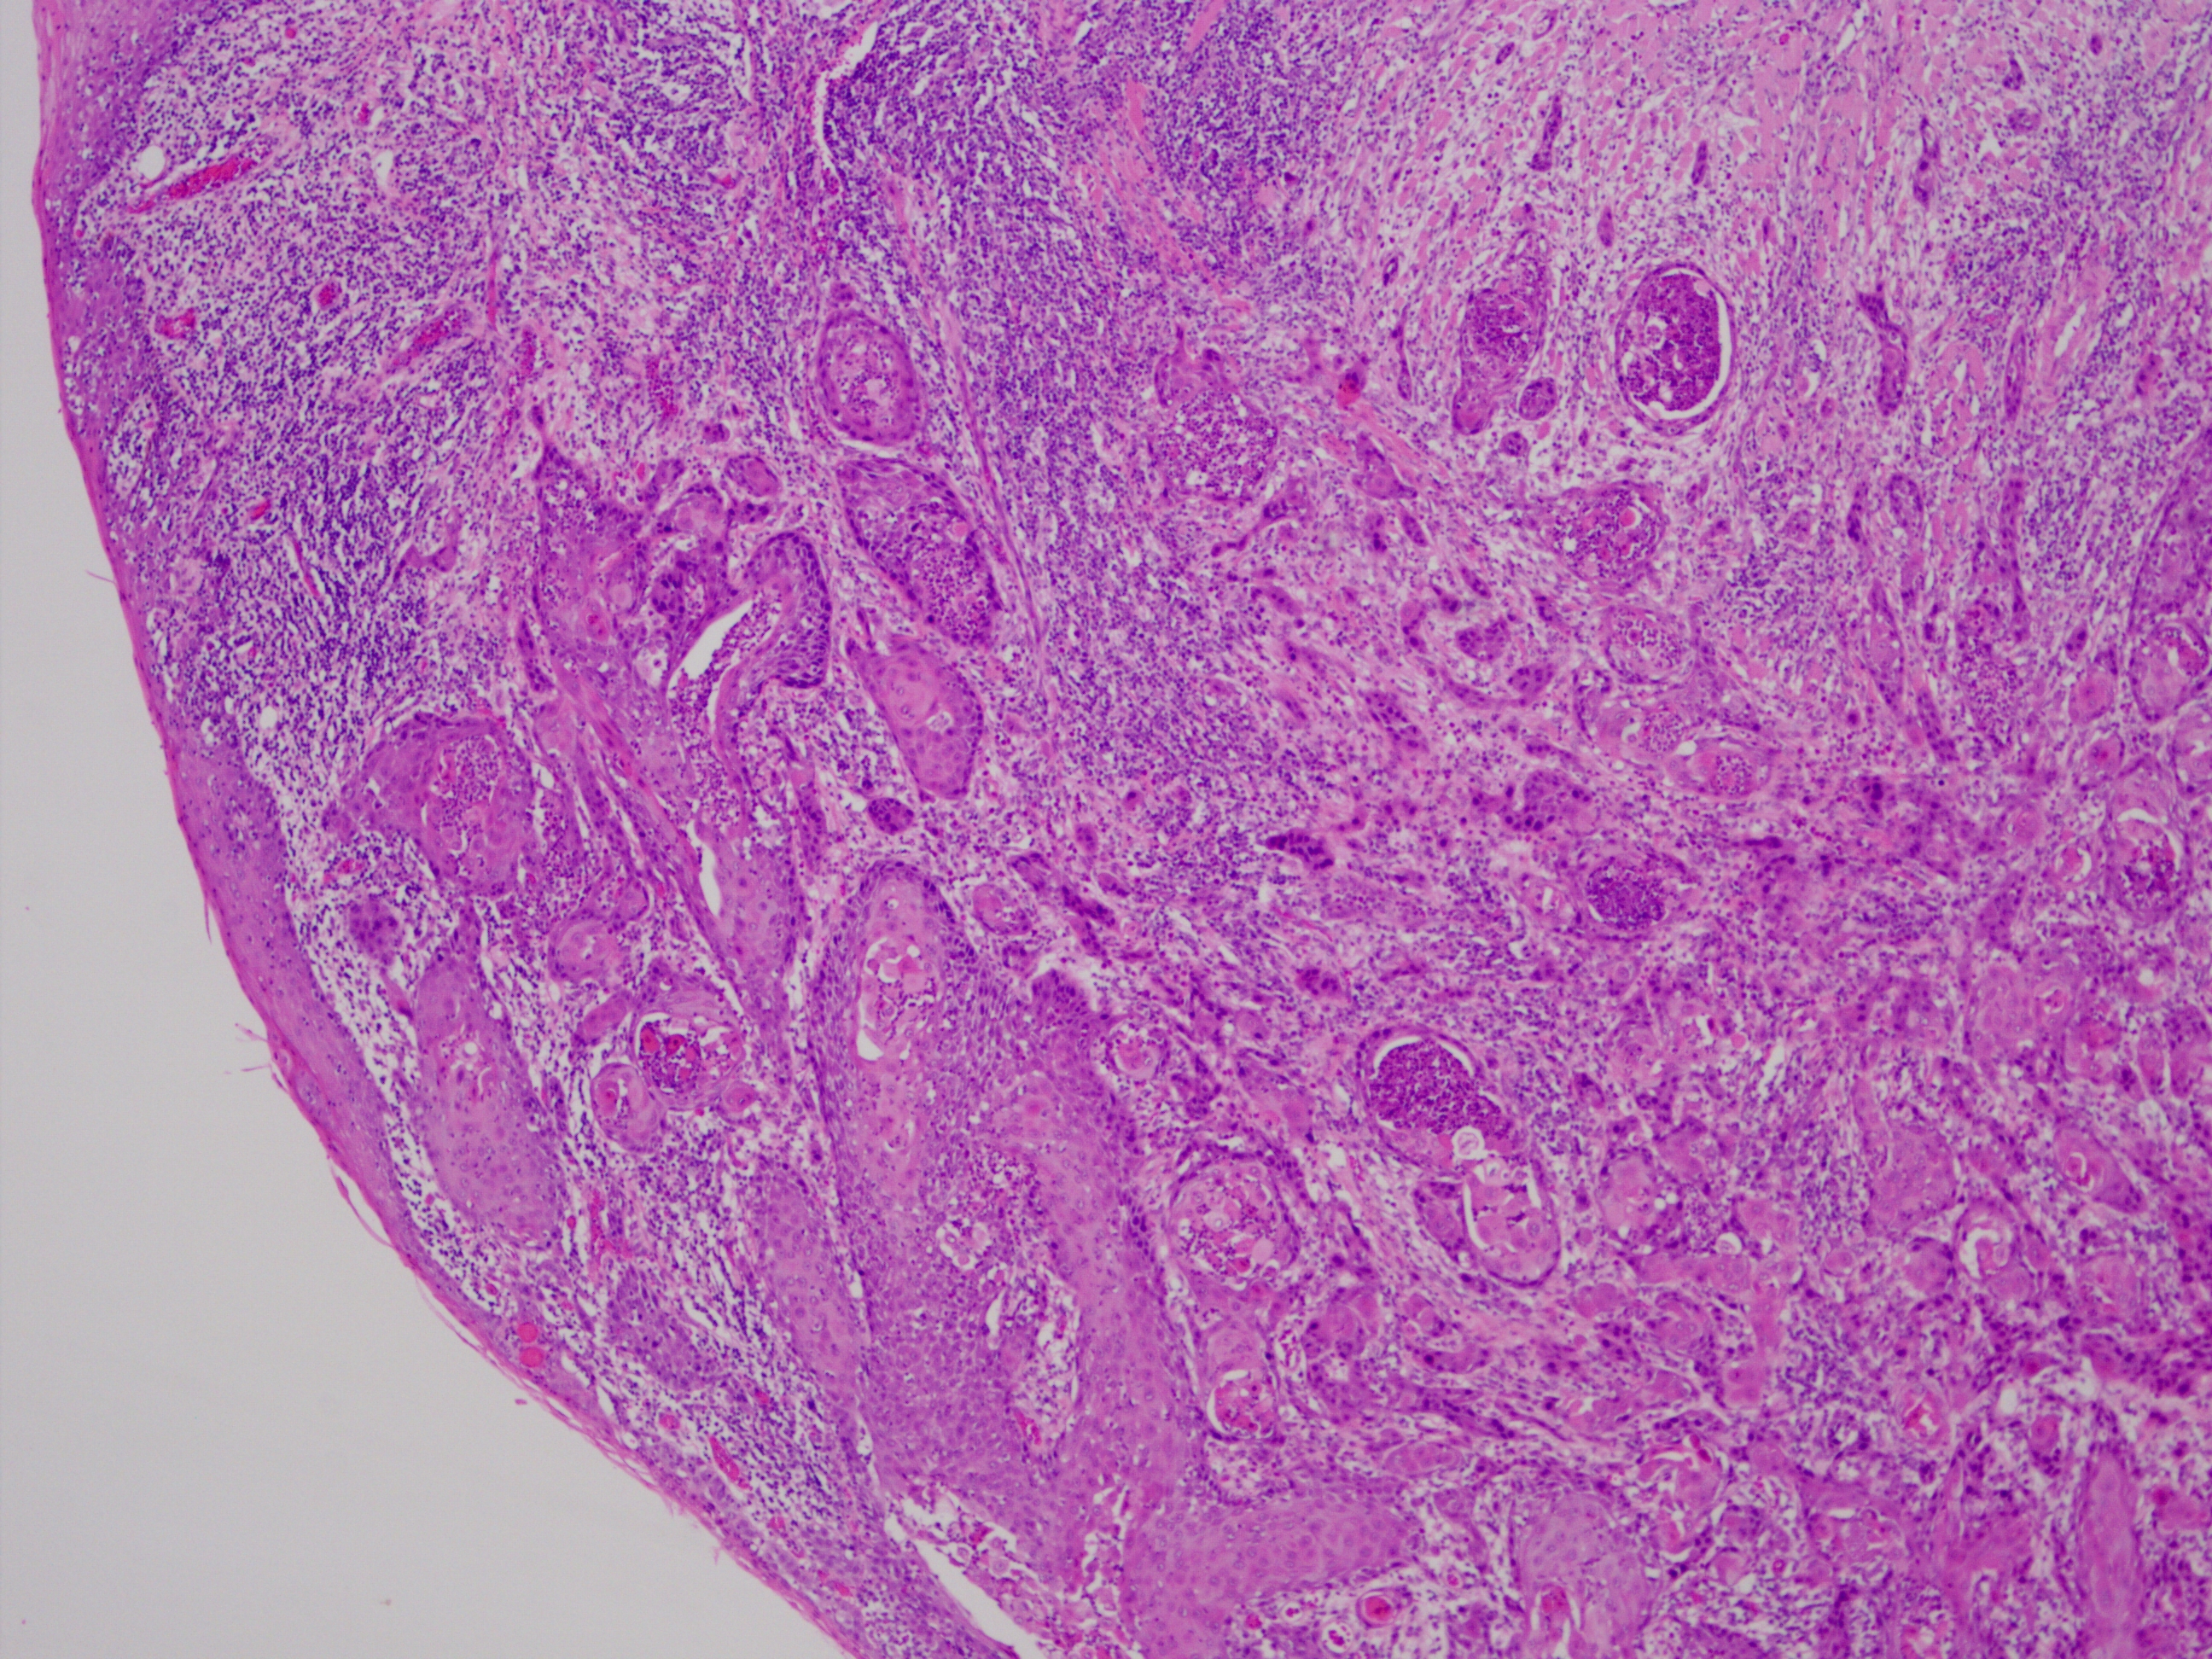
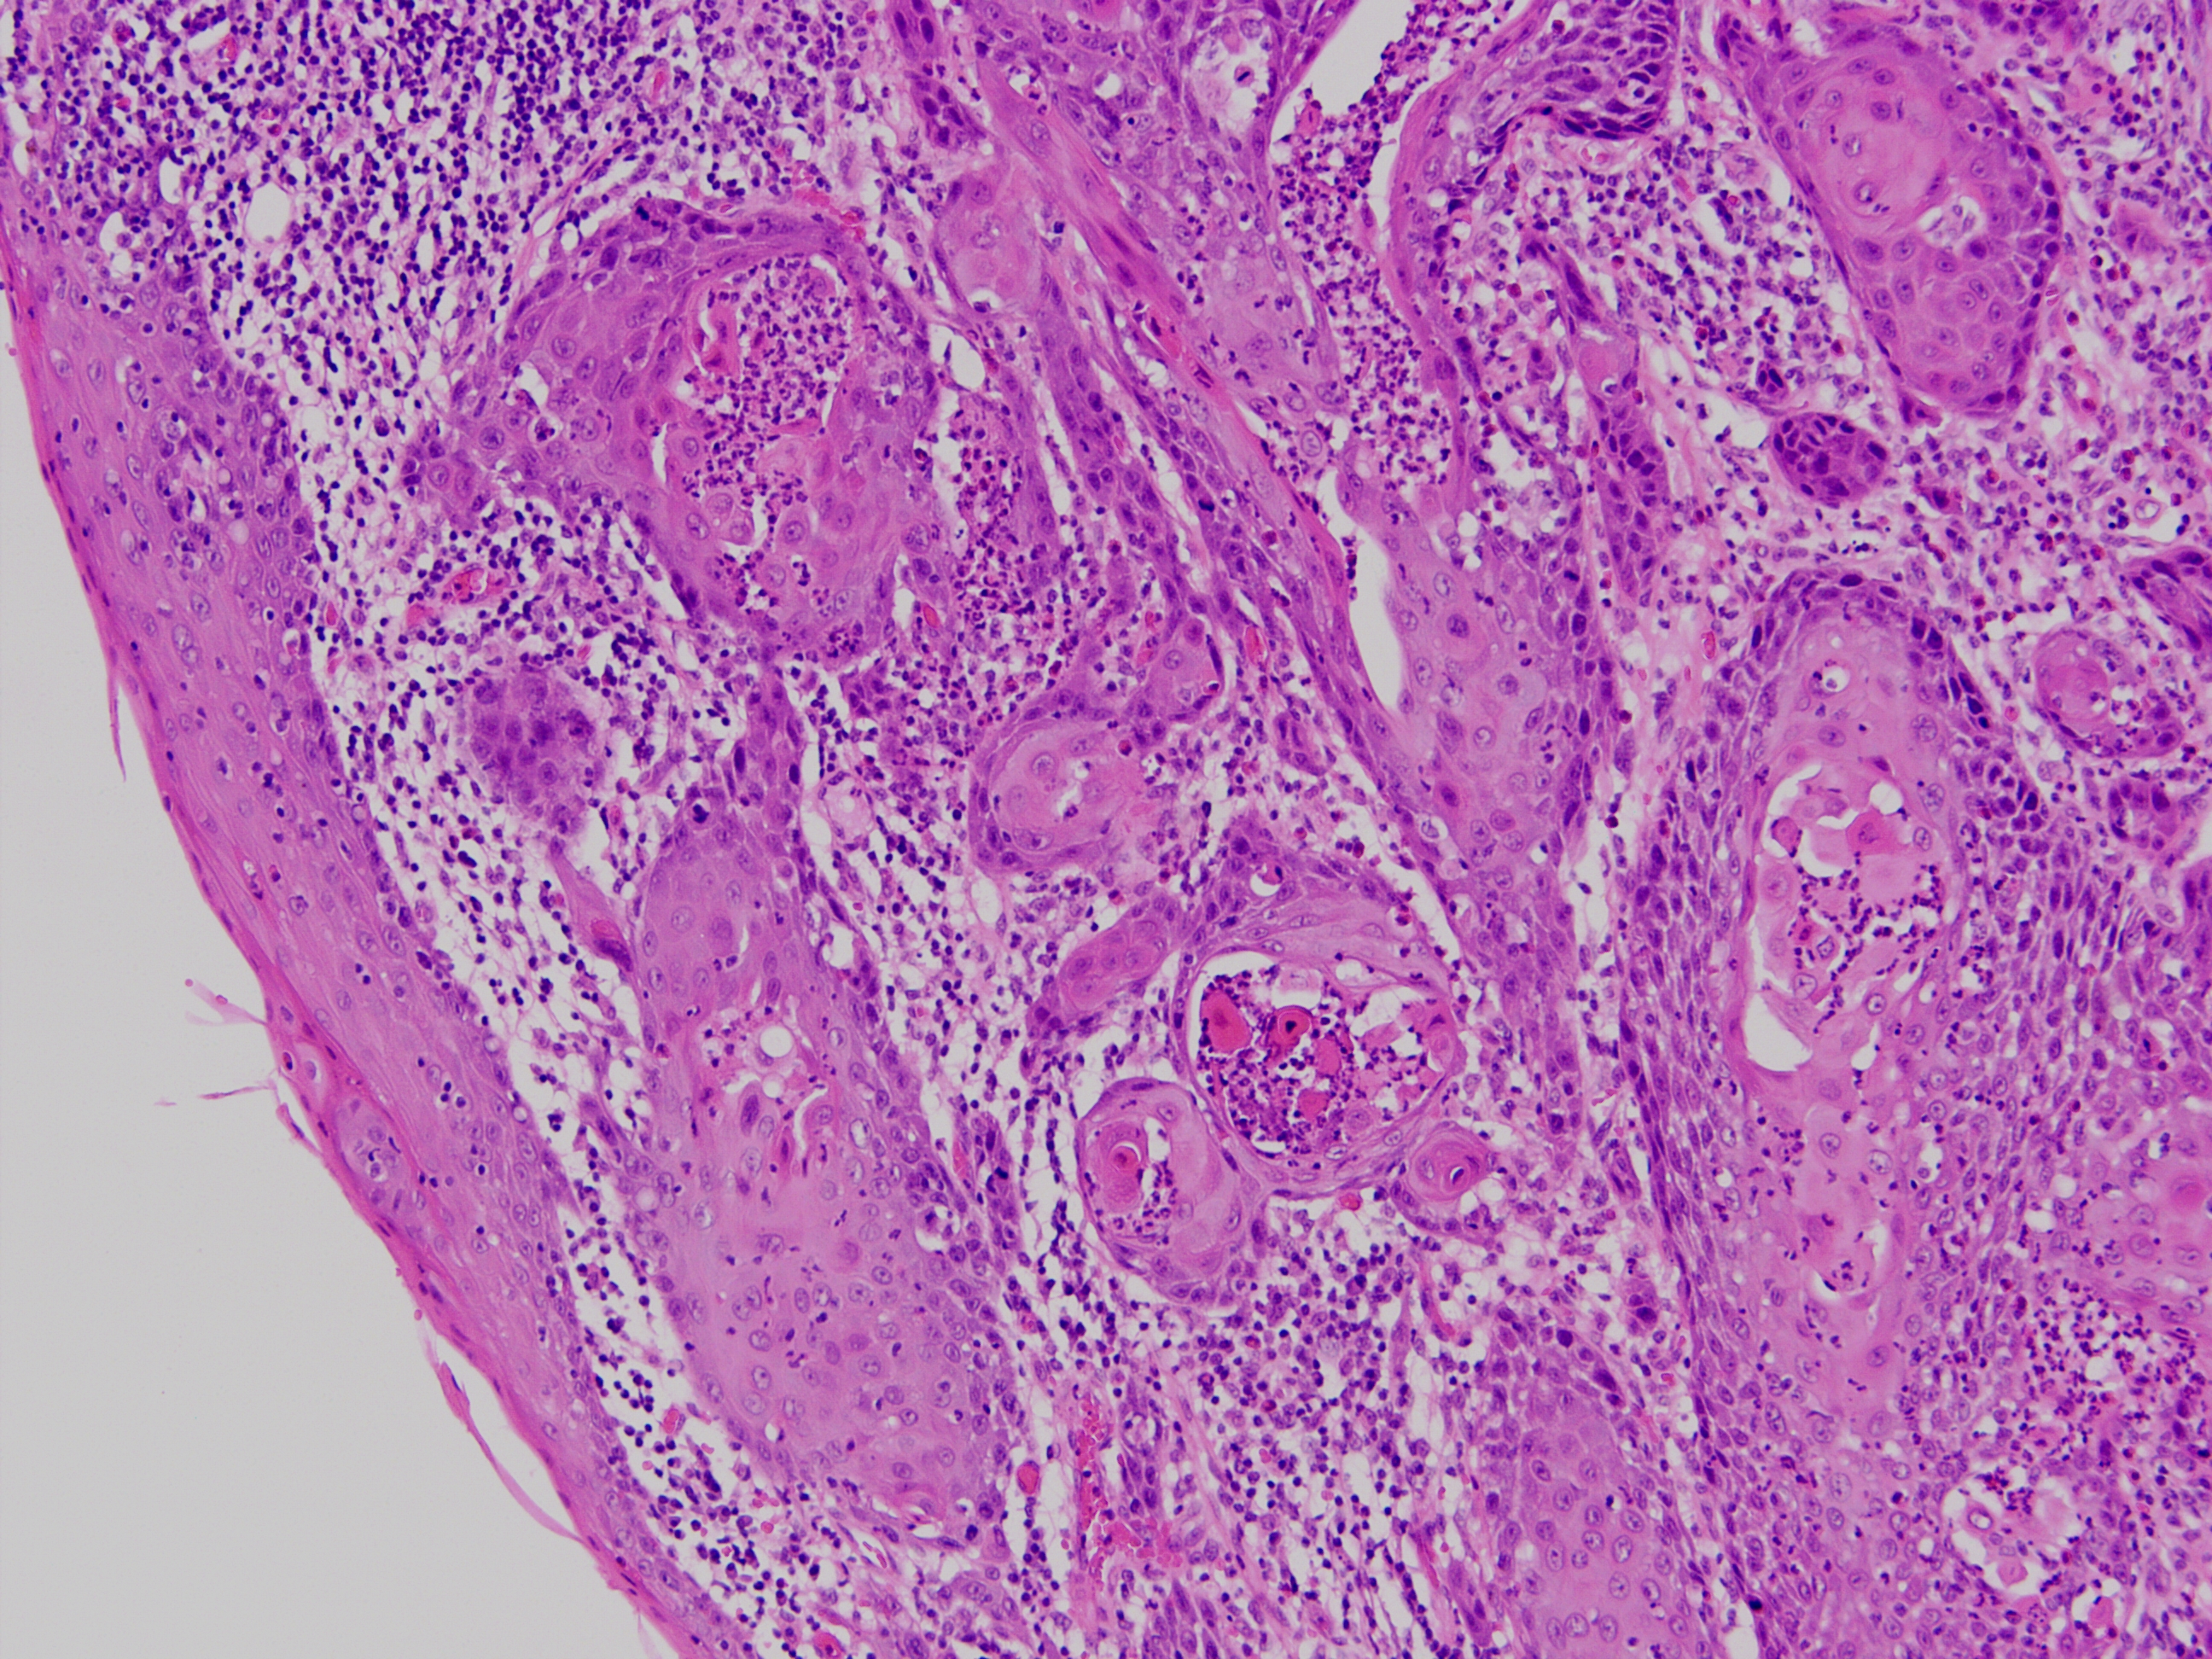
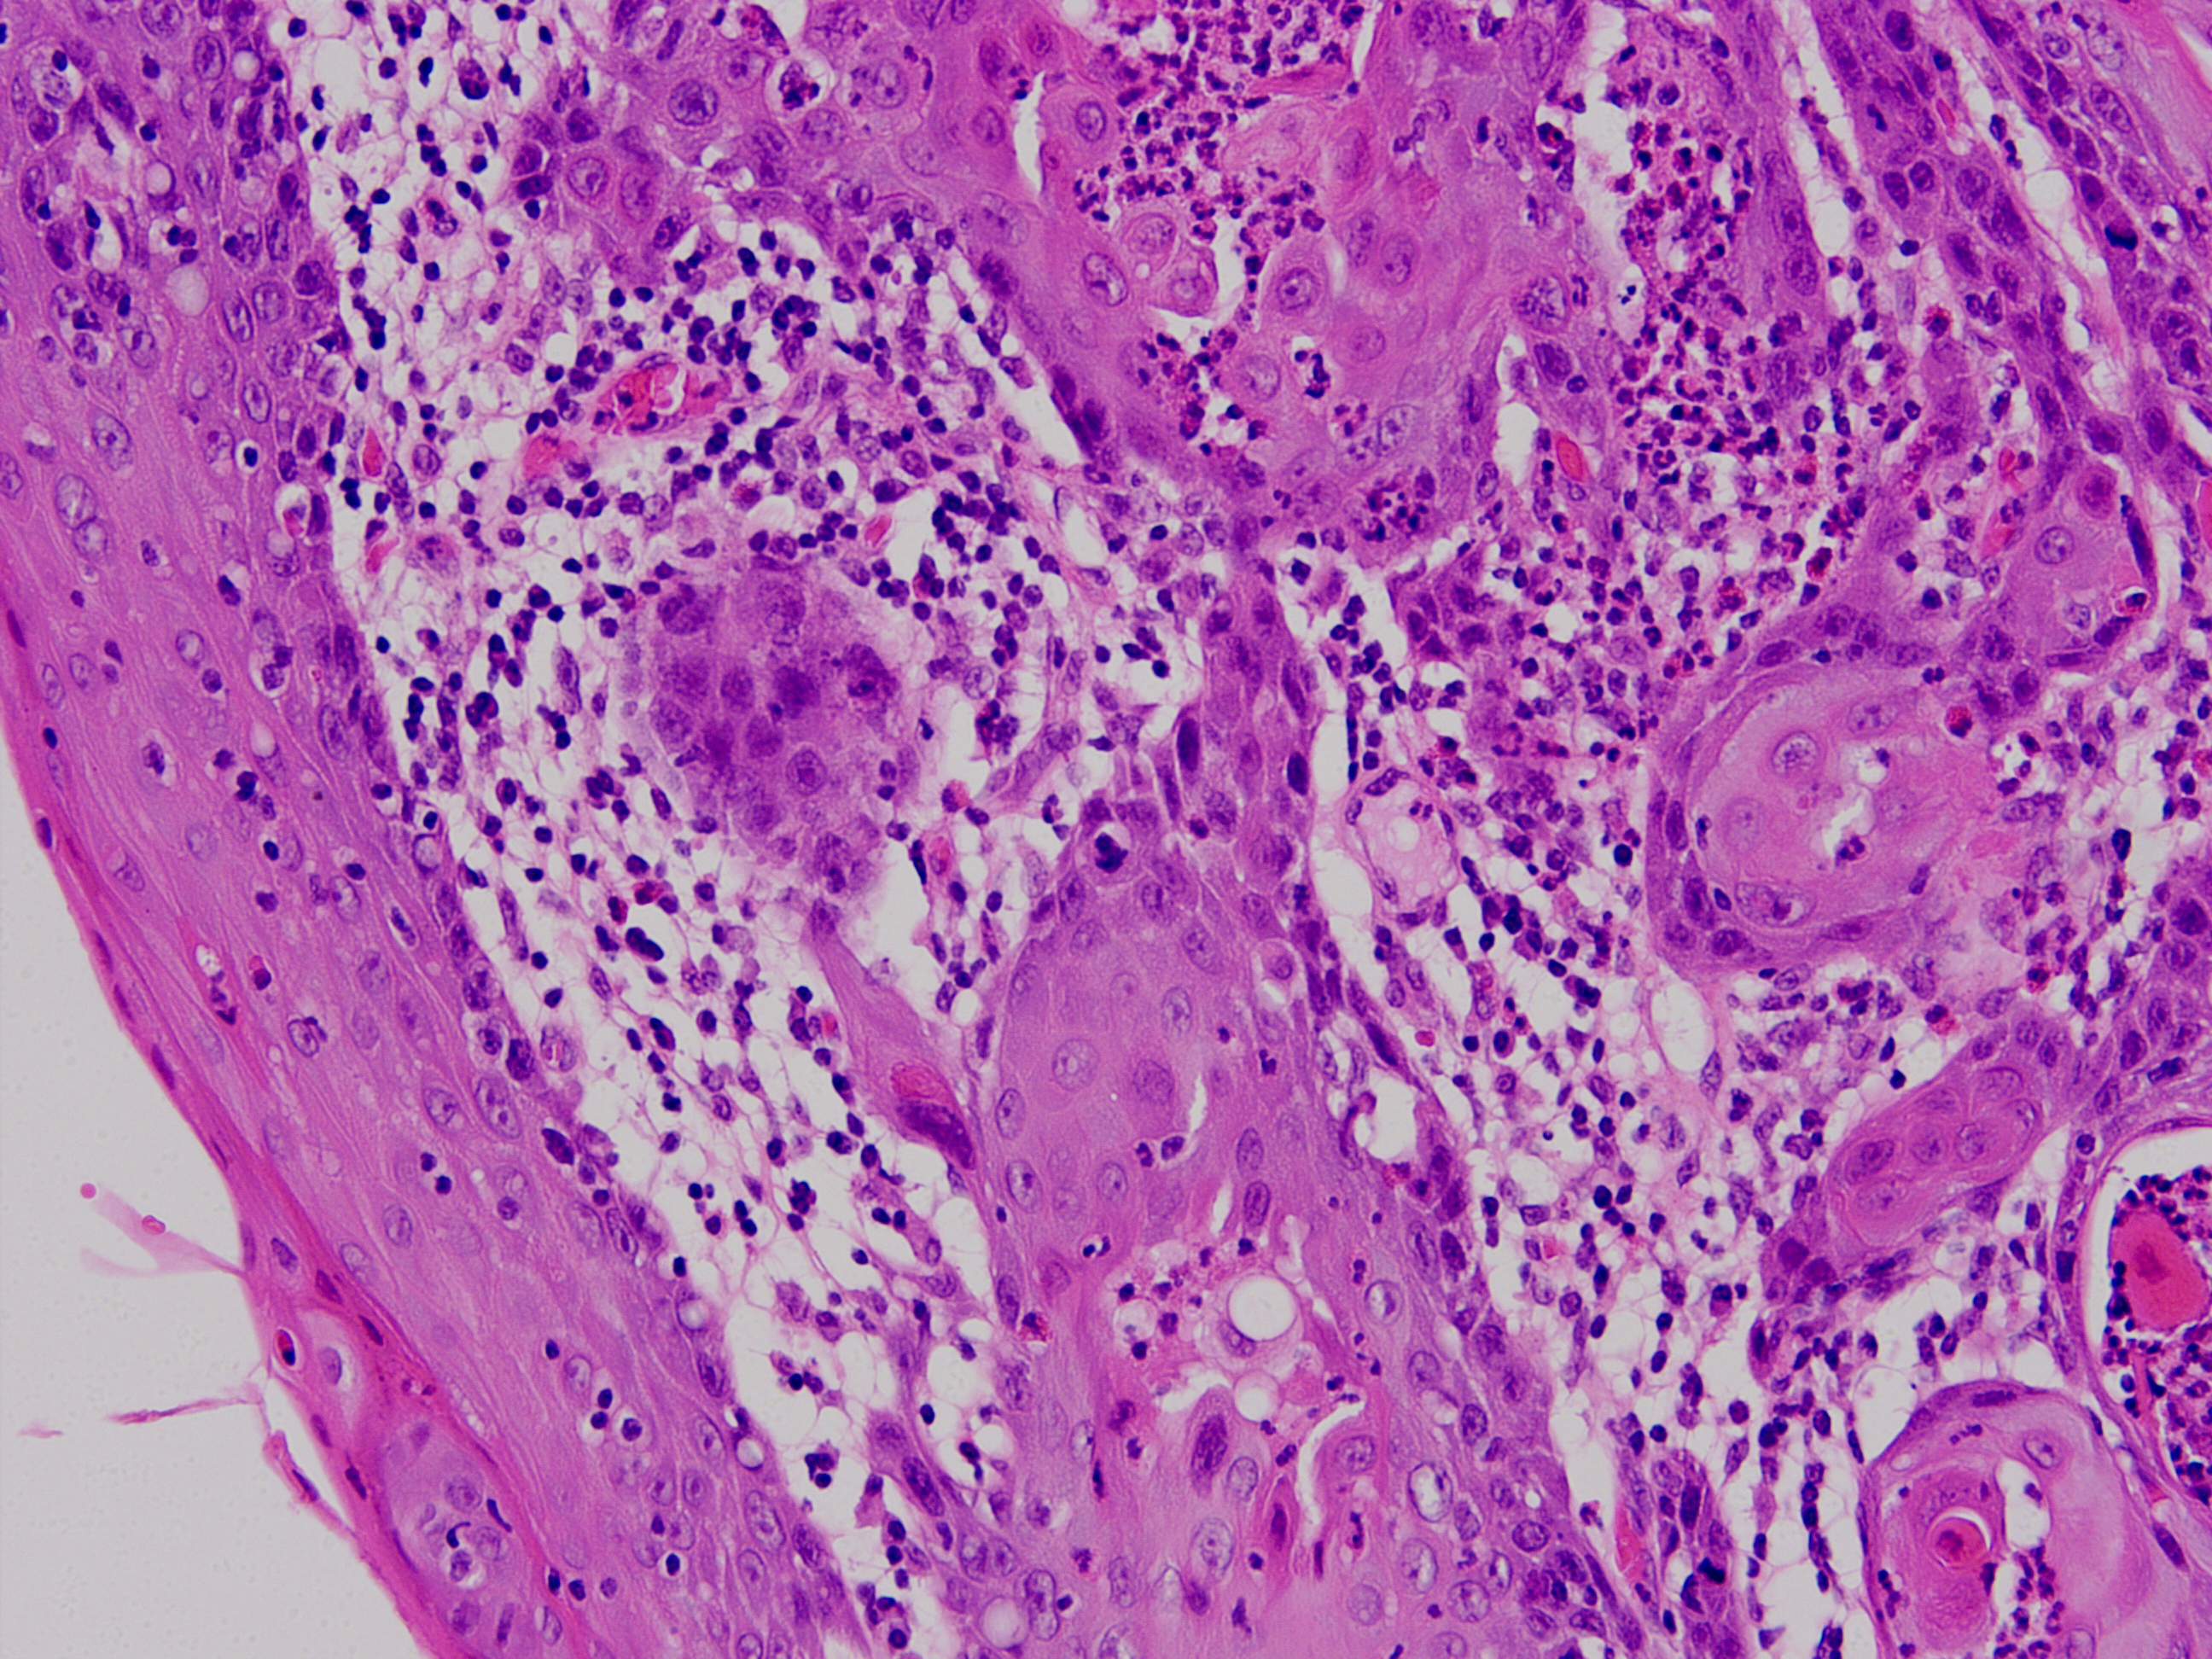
Light microscopy, hematoxylin and eosin stain, tissue from the tongue. In view is the tumor at original magnifications of x40, x100 and x200, in that order.
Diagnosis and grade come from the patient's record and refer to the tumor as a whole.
The recorded diagnosis is squamous cell carcinoma (SCC), moderately differentiated.